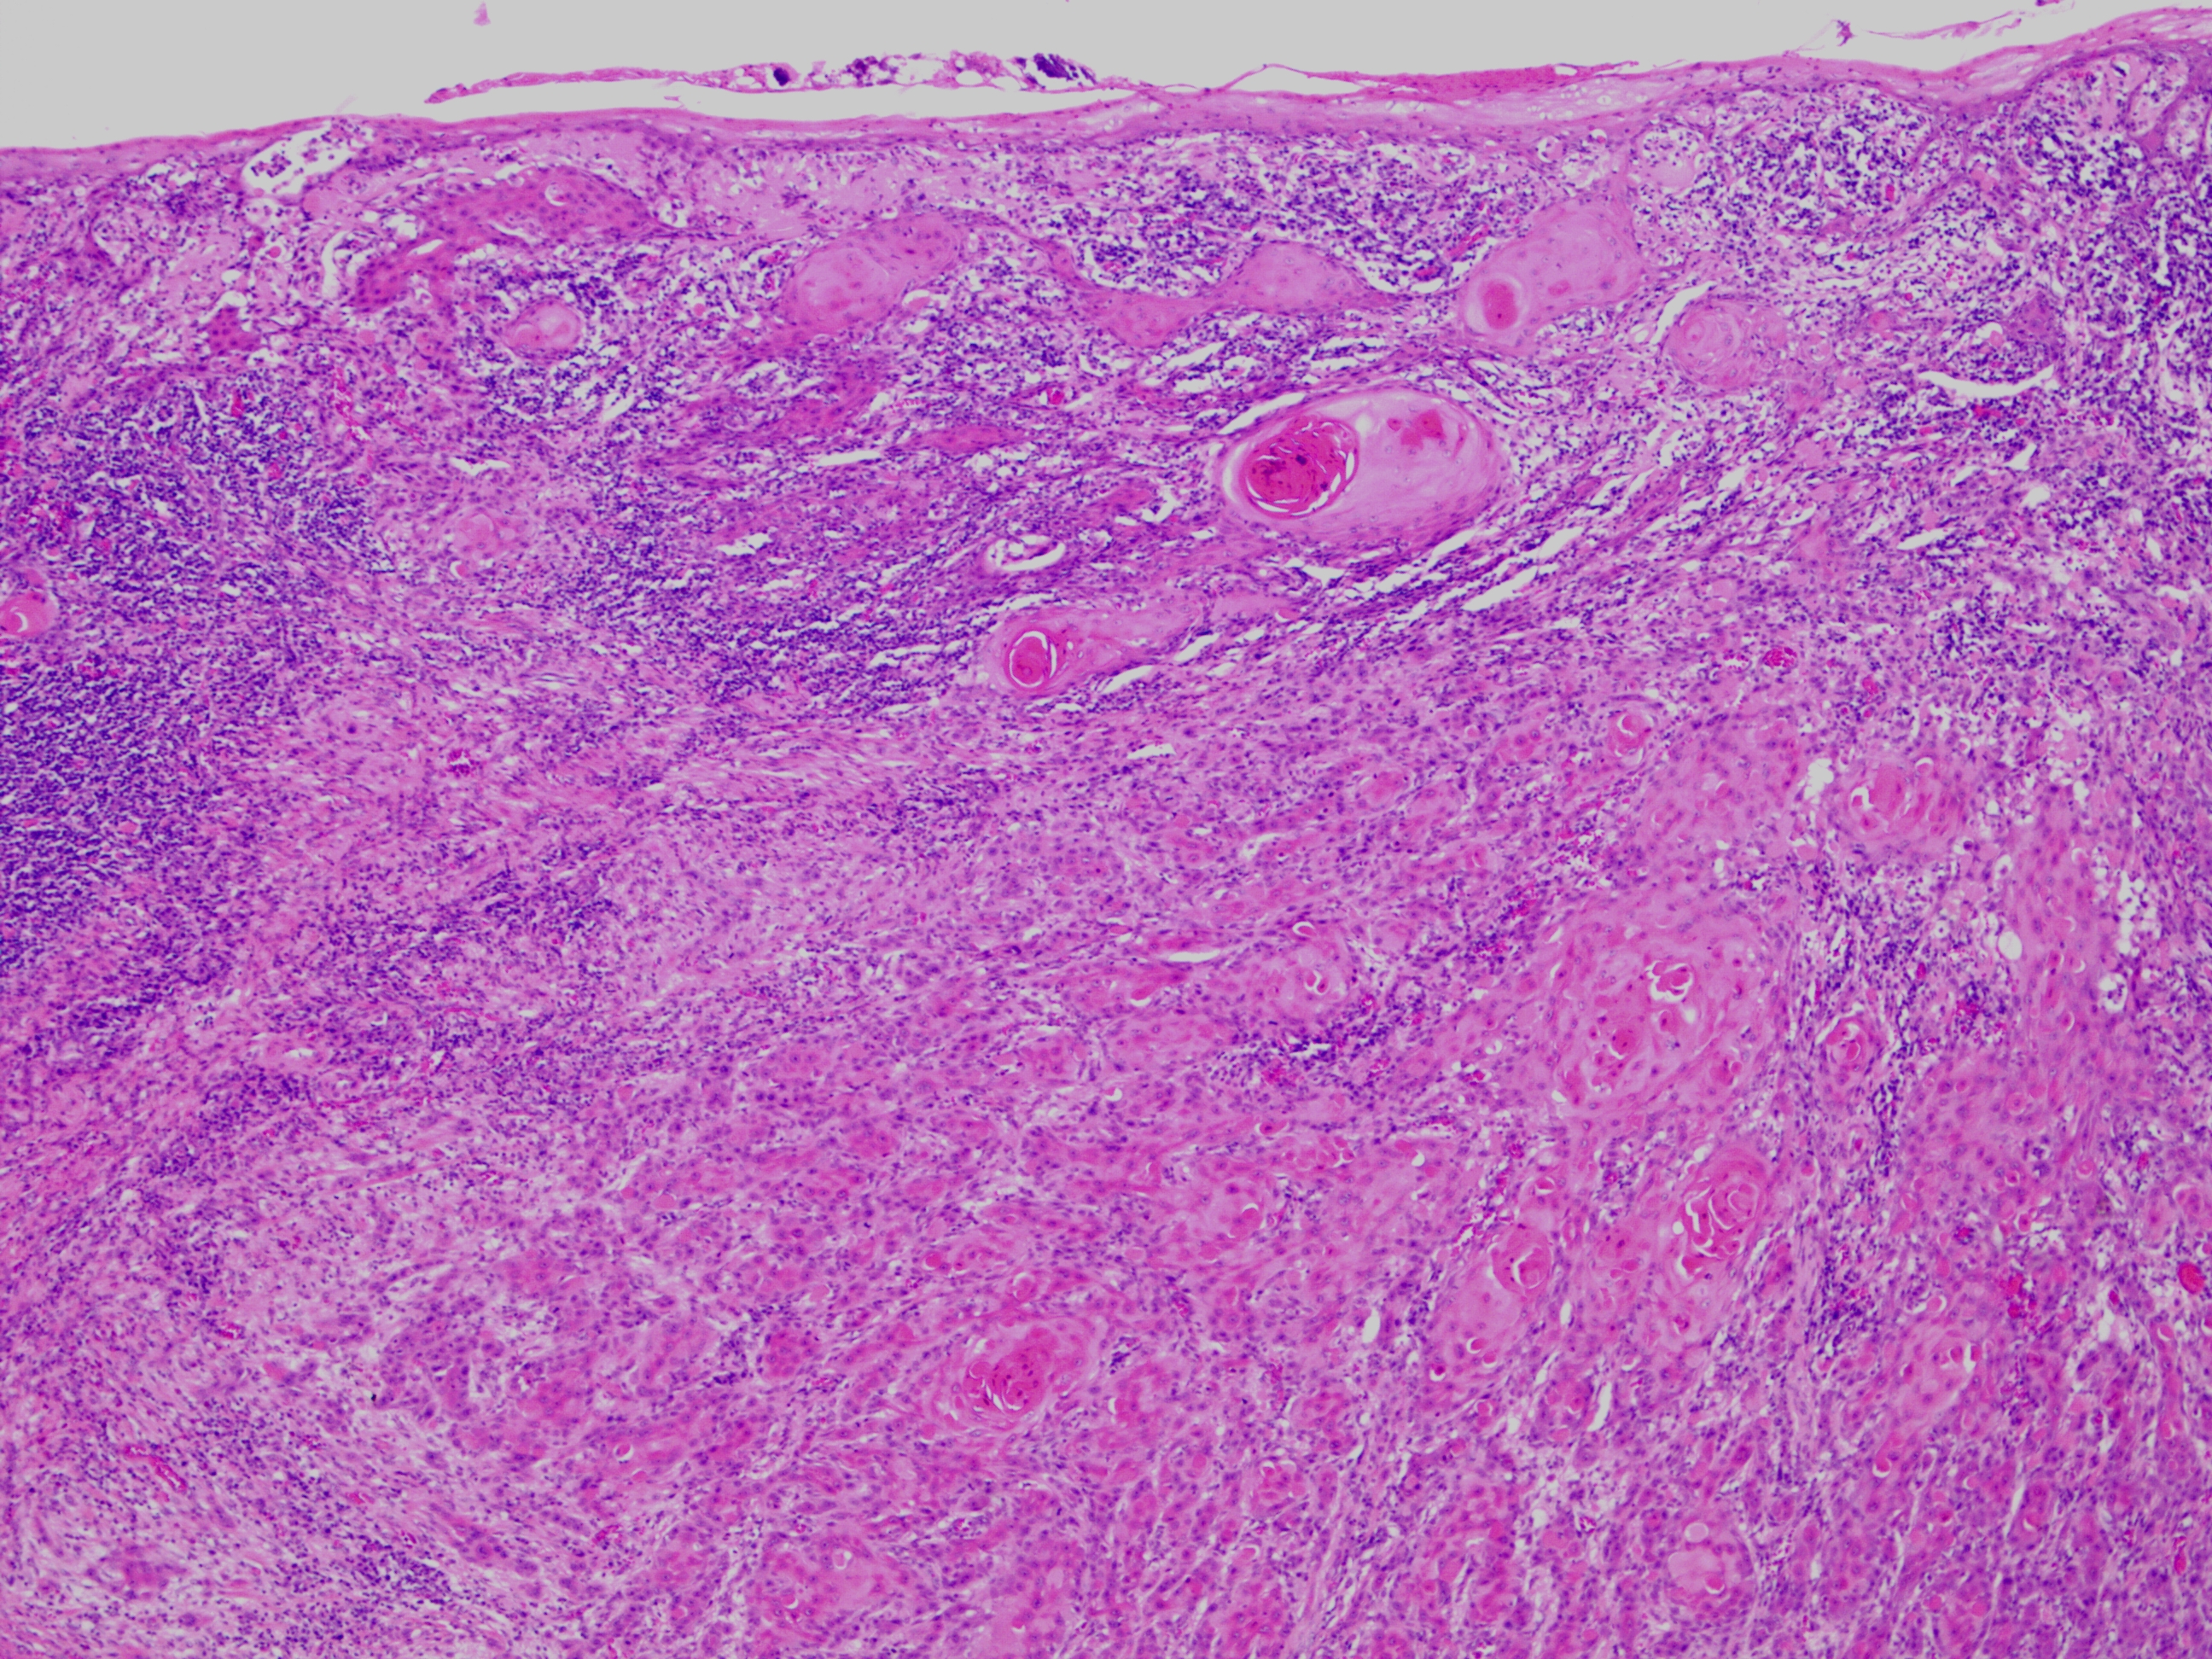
Image 1: H&E stain, original magnification ×40.
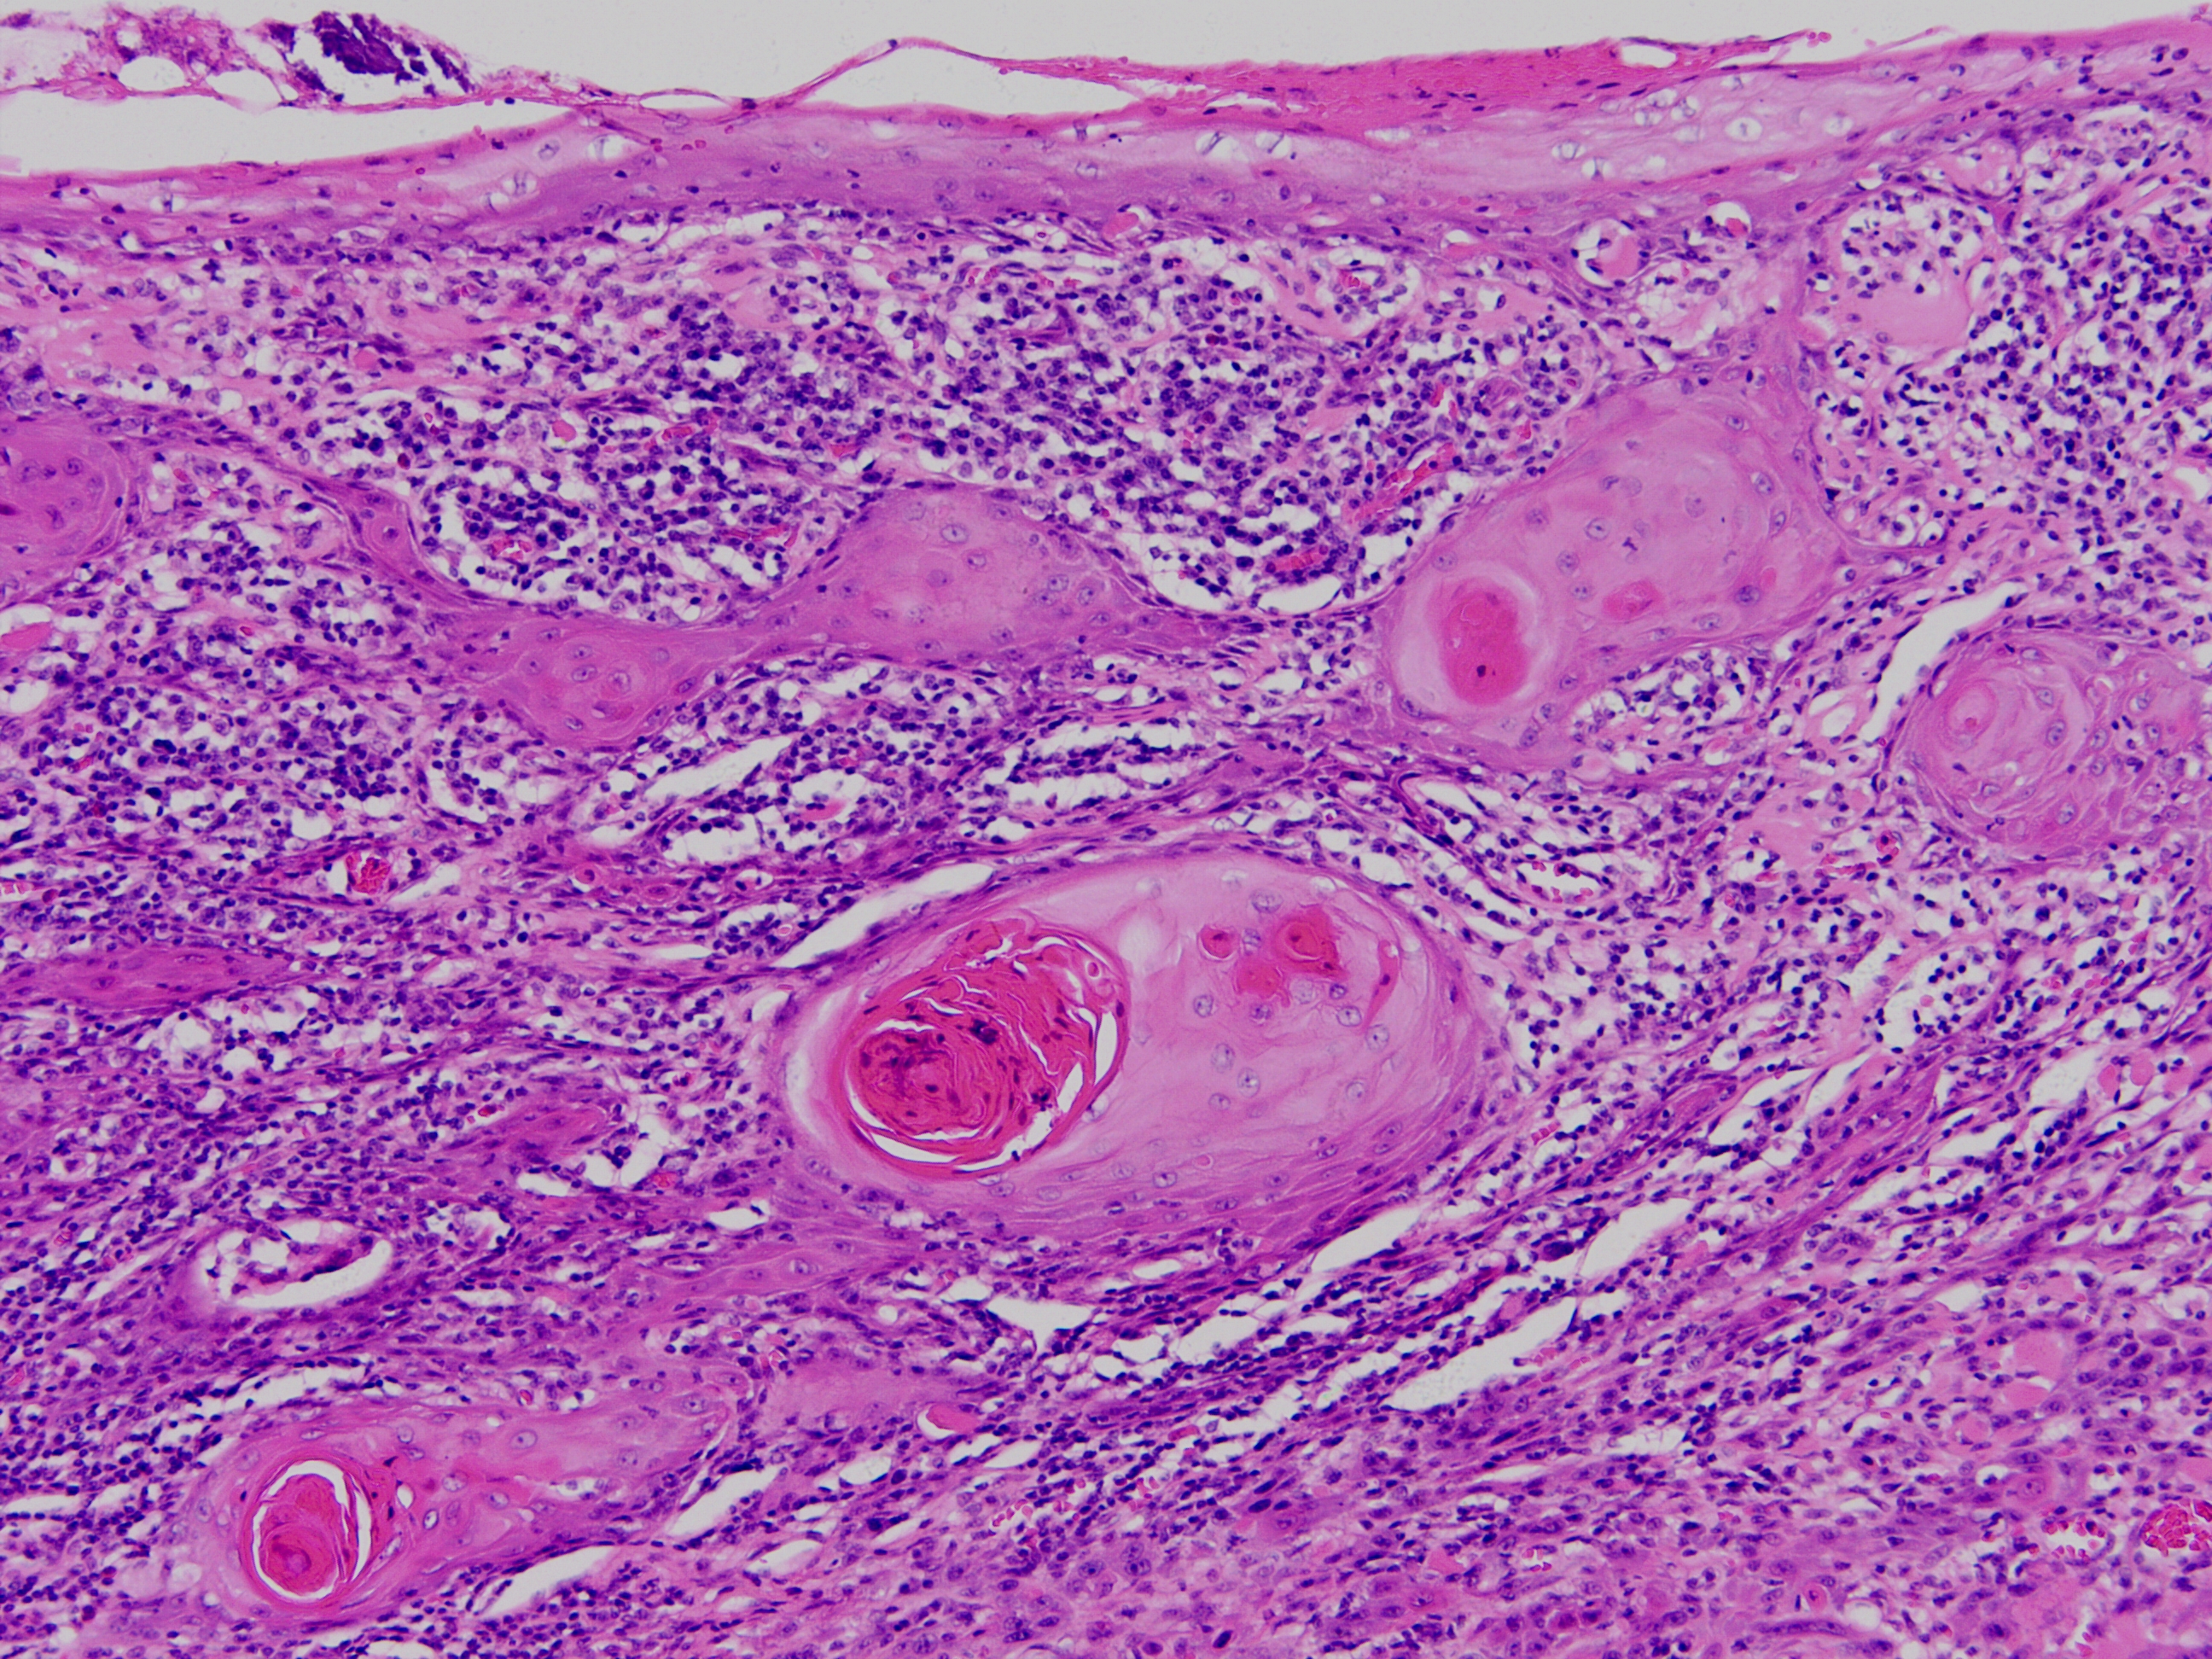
Image 2: H&E stain, original magnification ×100.
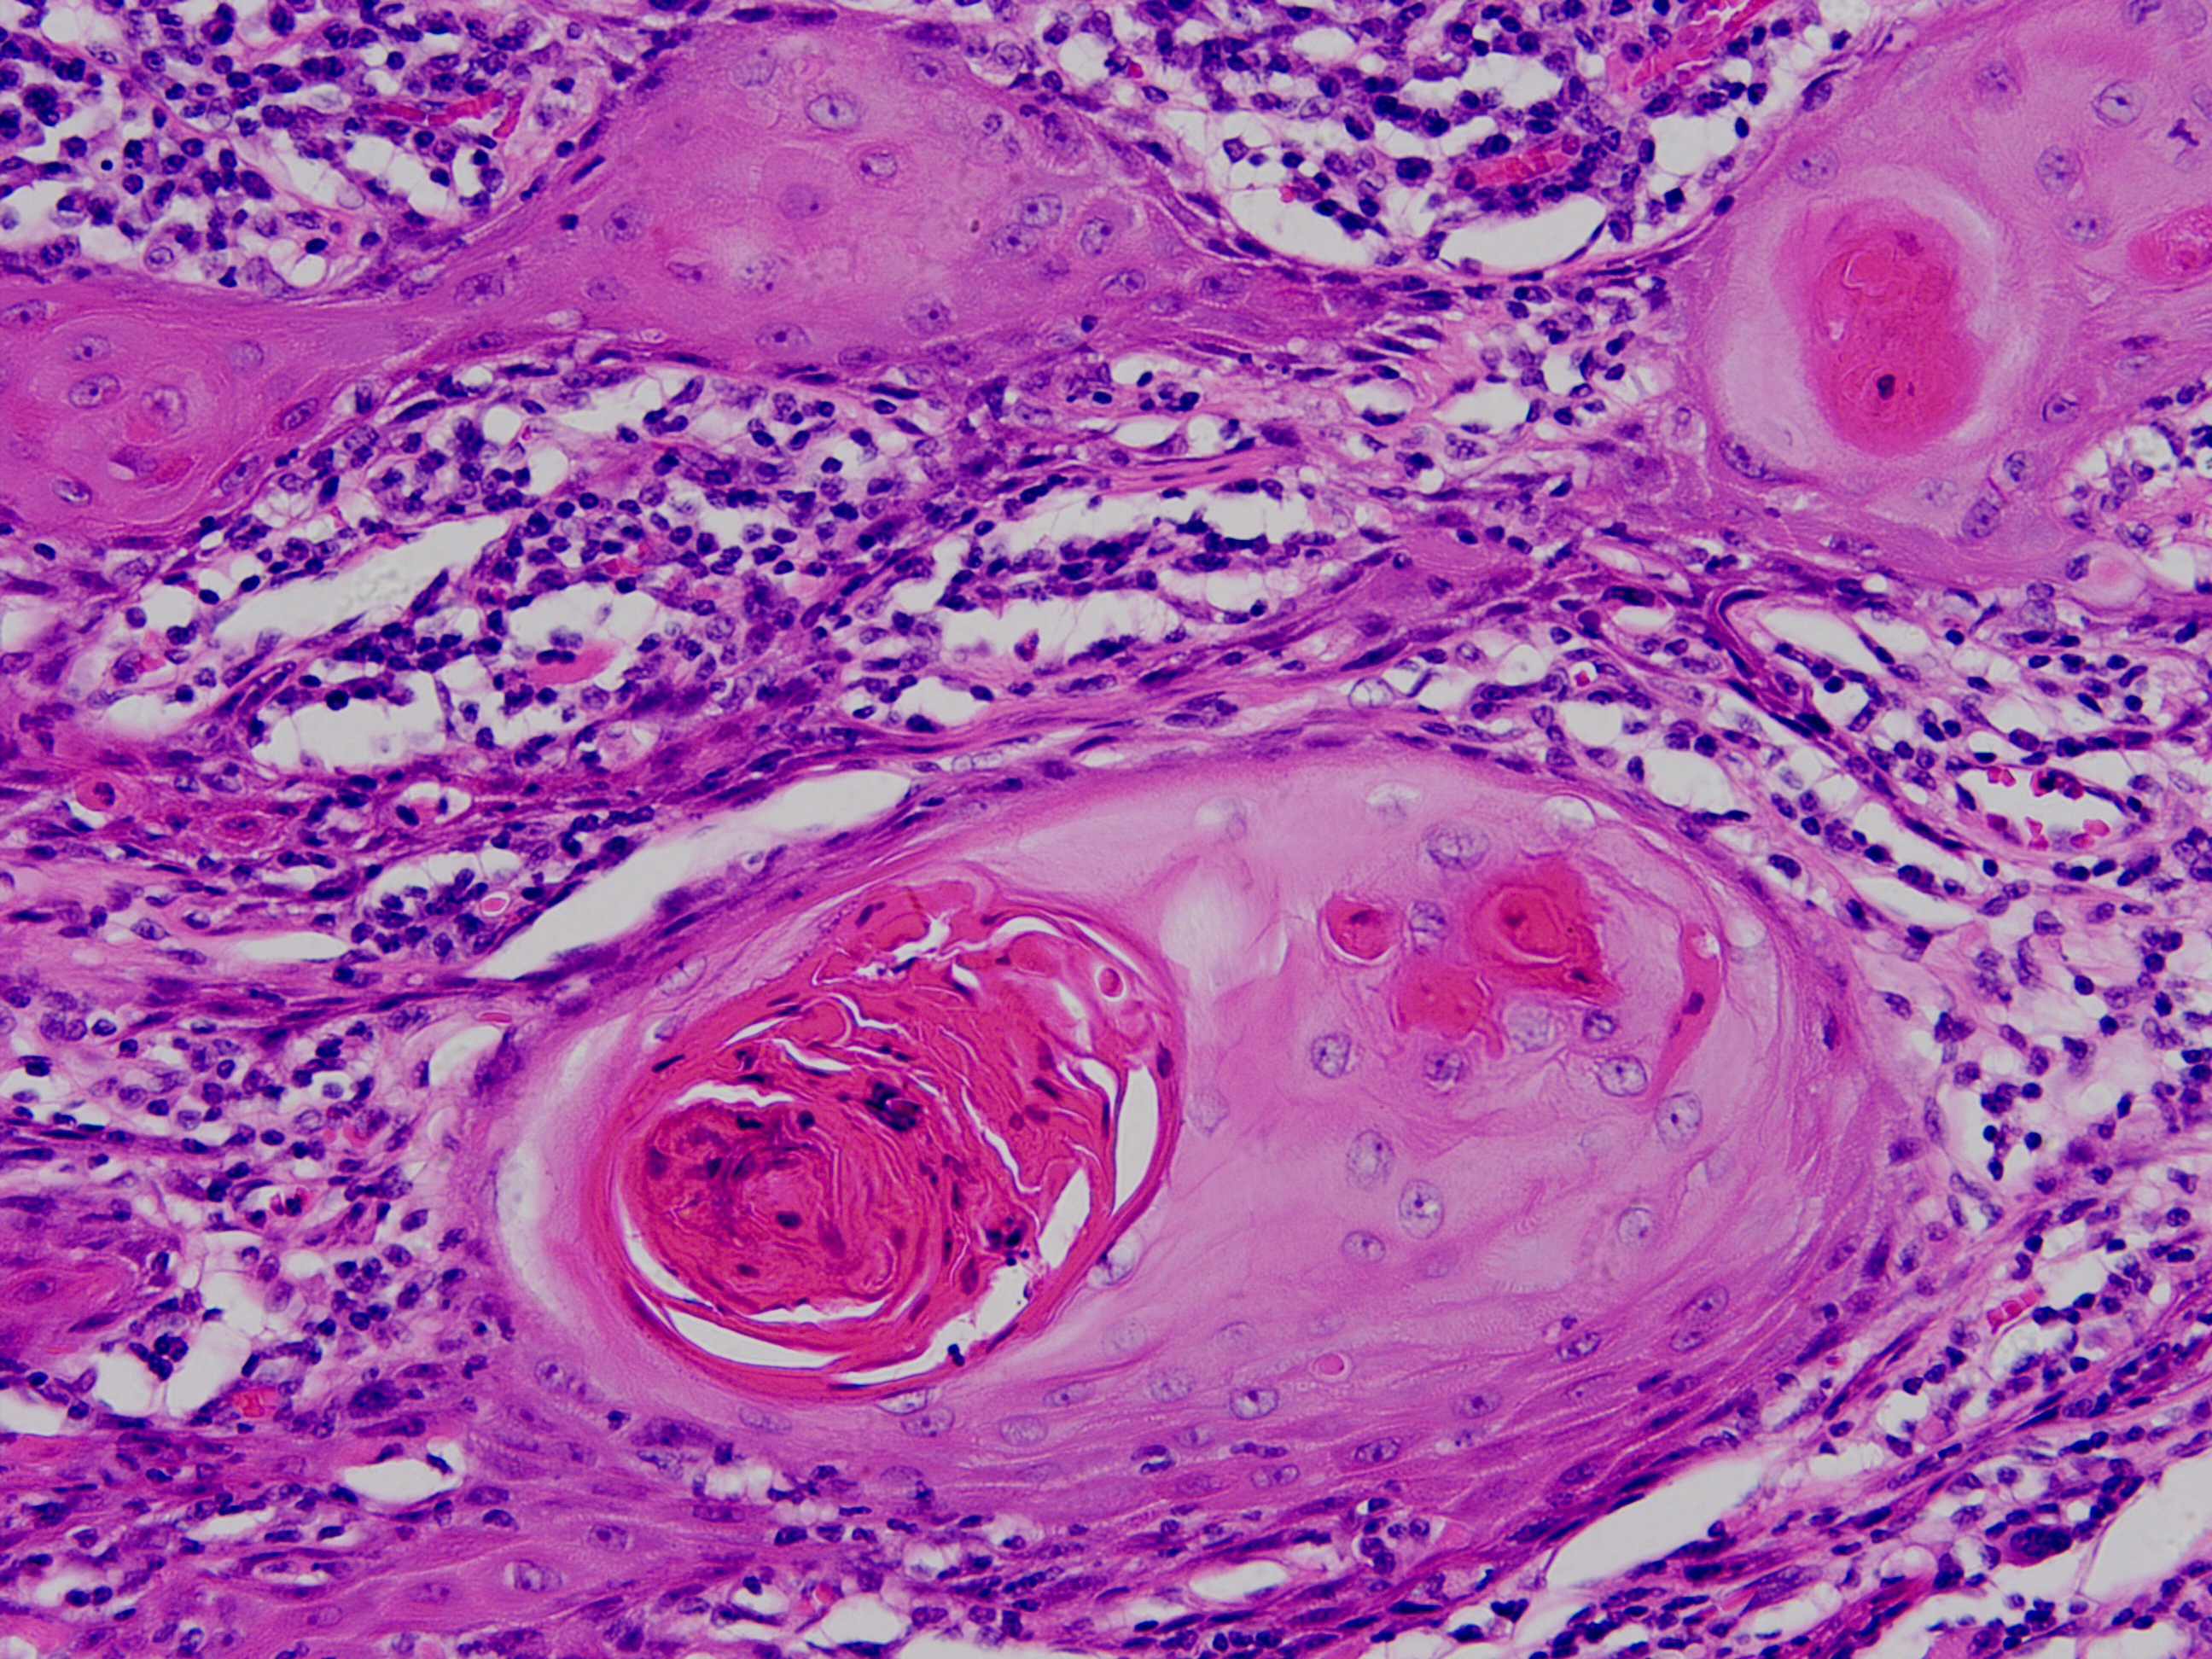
Image 3: H&E stain, original magnification ×200.
Histology of a lesion of the gingiva or jaw (H&E). The pathologist photographed the core of the tumor.
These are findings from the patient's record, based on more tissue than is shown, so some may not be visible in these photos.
The diagnosis is well differentiated squamous cell carcinoma (G1). There is no record of perineural invasion, vascular invasion or metastasis to head and neck lymph nodes. The resection margin was negative.